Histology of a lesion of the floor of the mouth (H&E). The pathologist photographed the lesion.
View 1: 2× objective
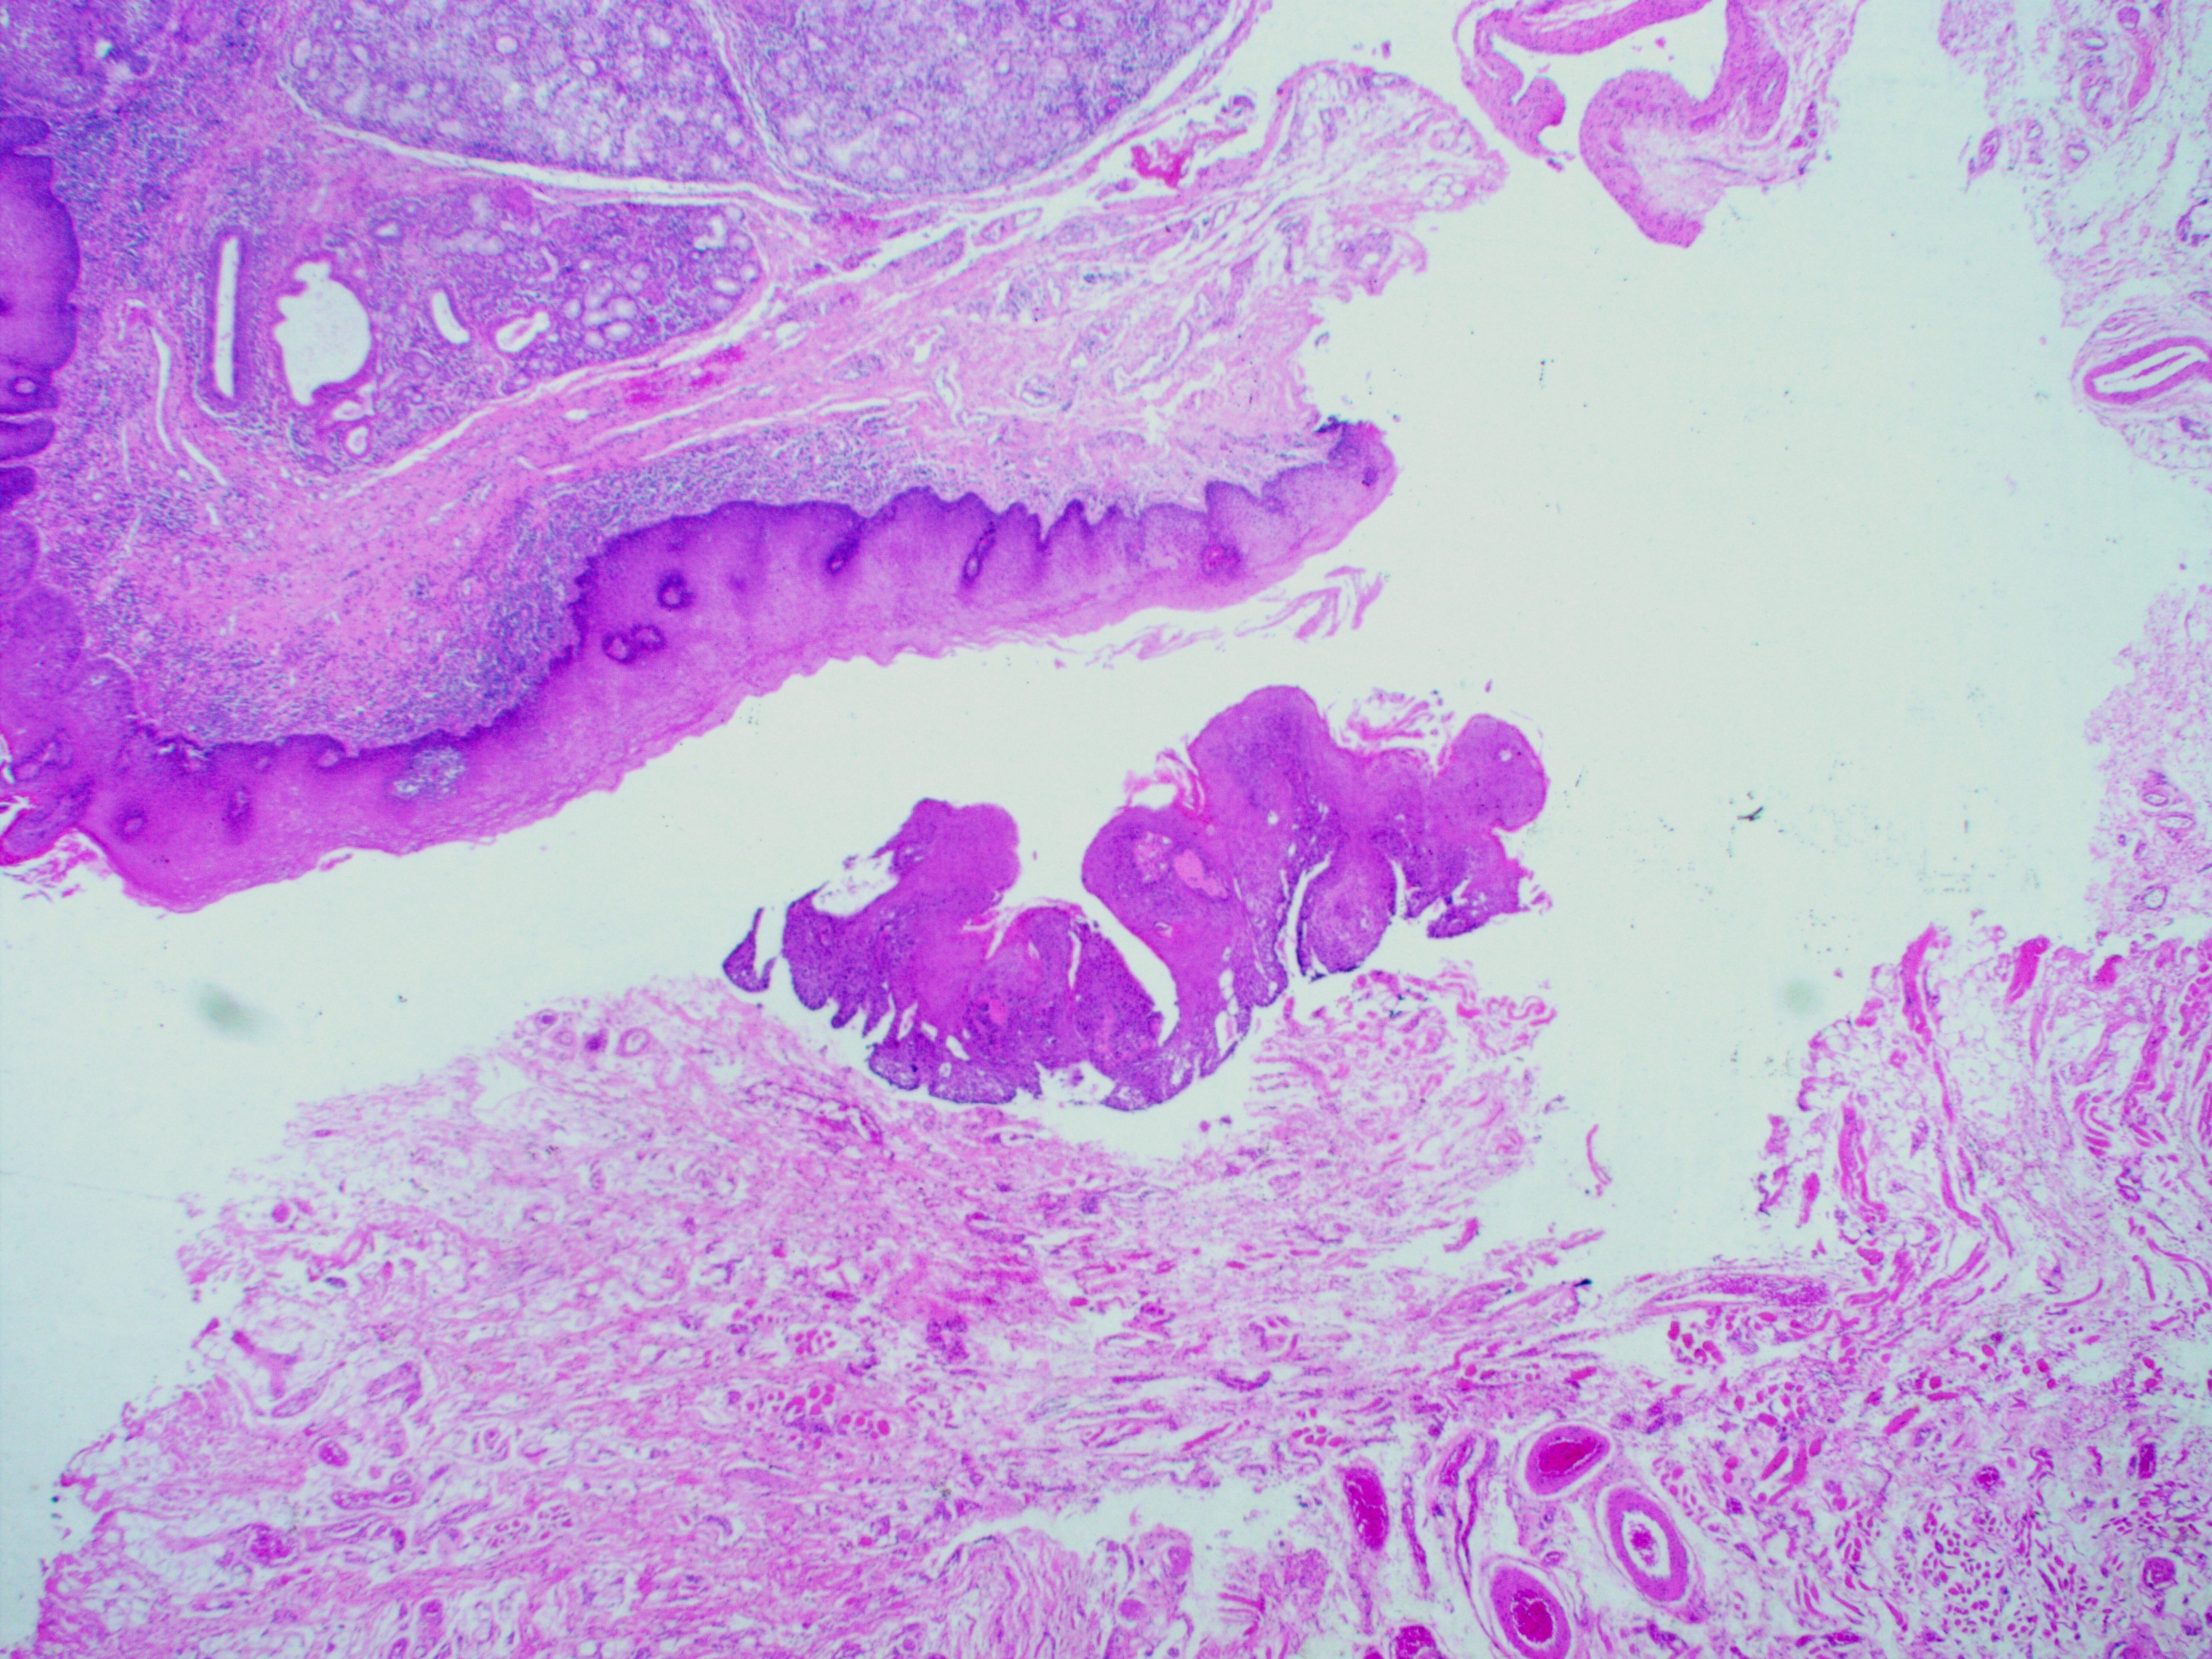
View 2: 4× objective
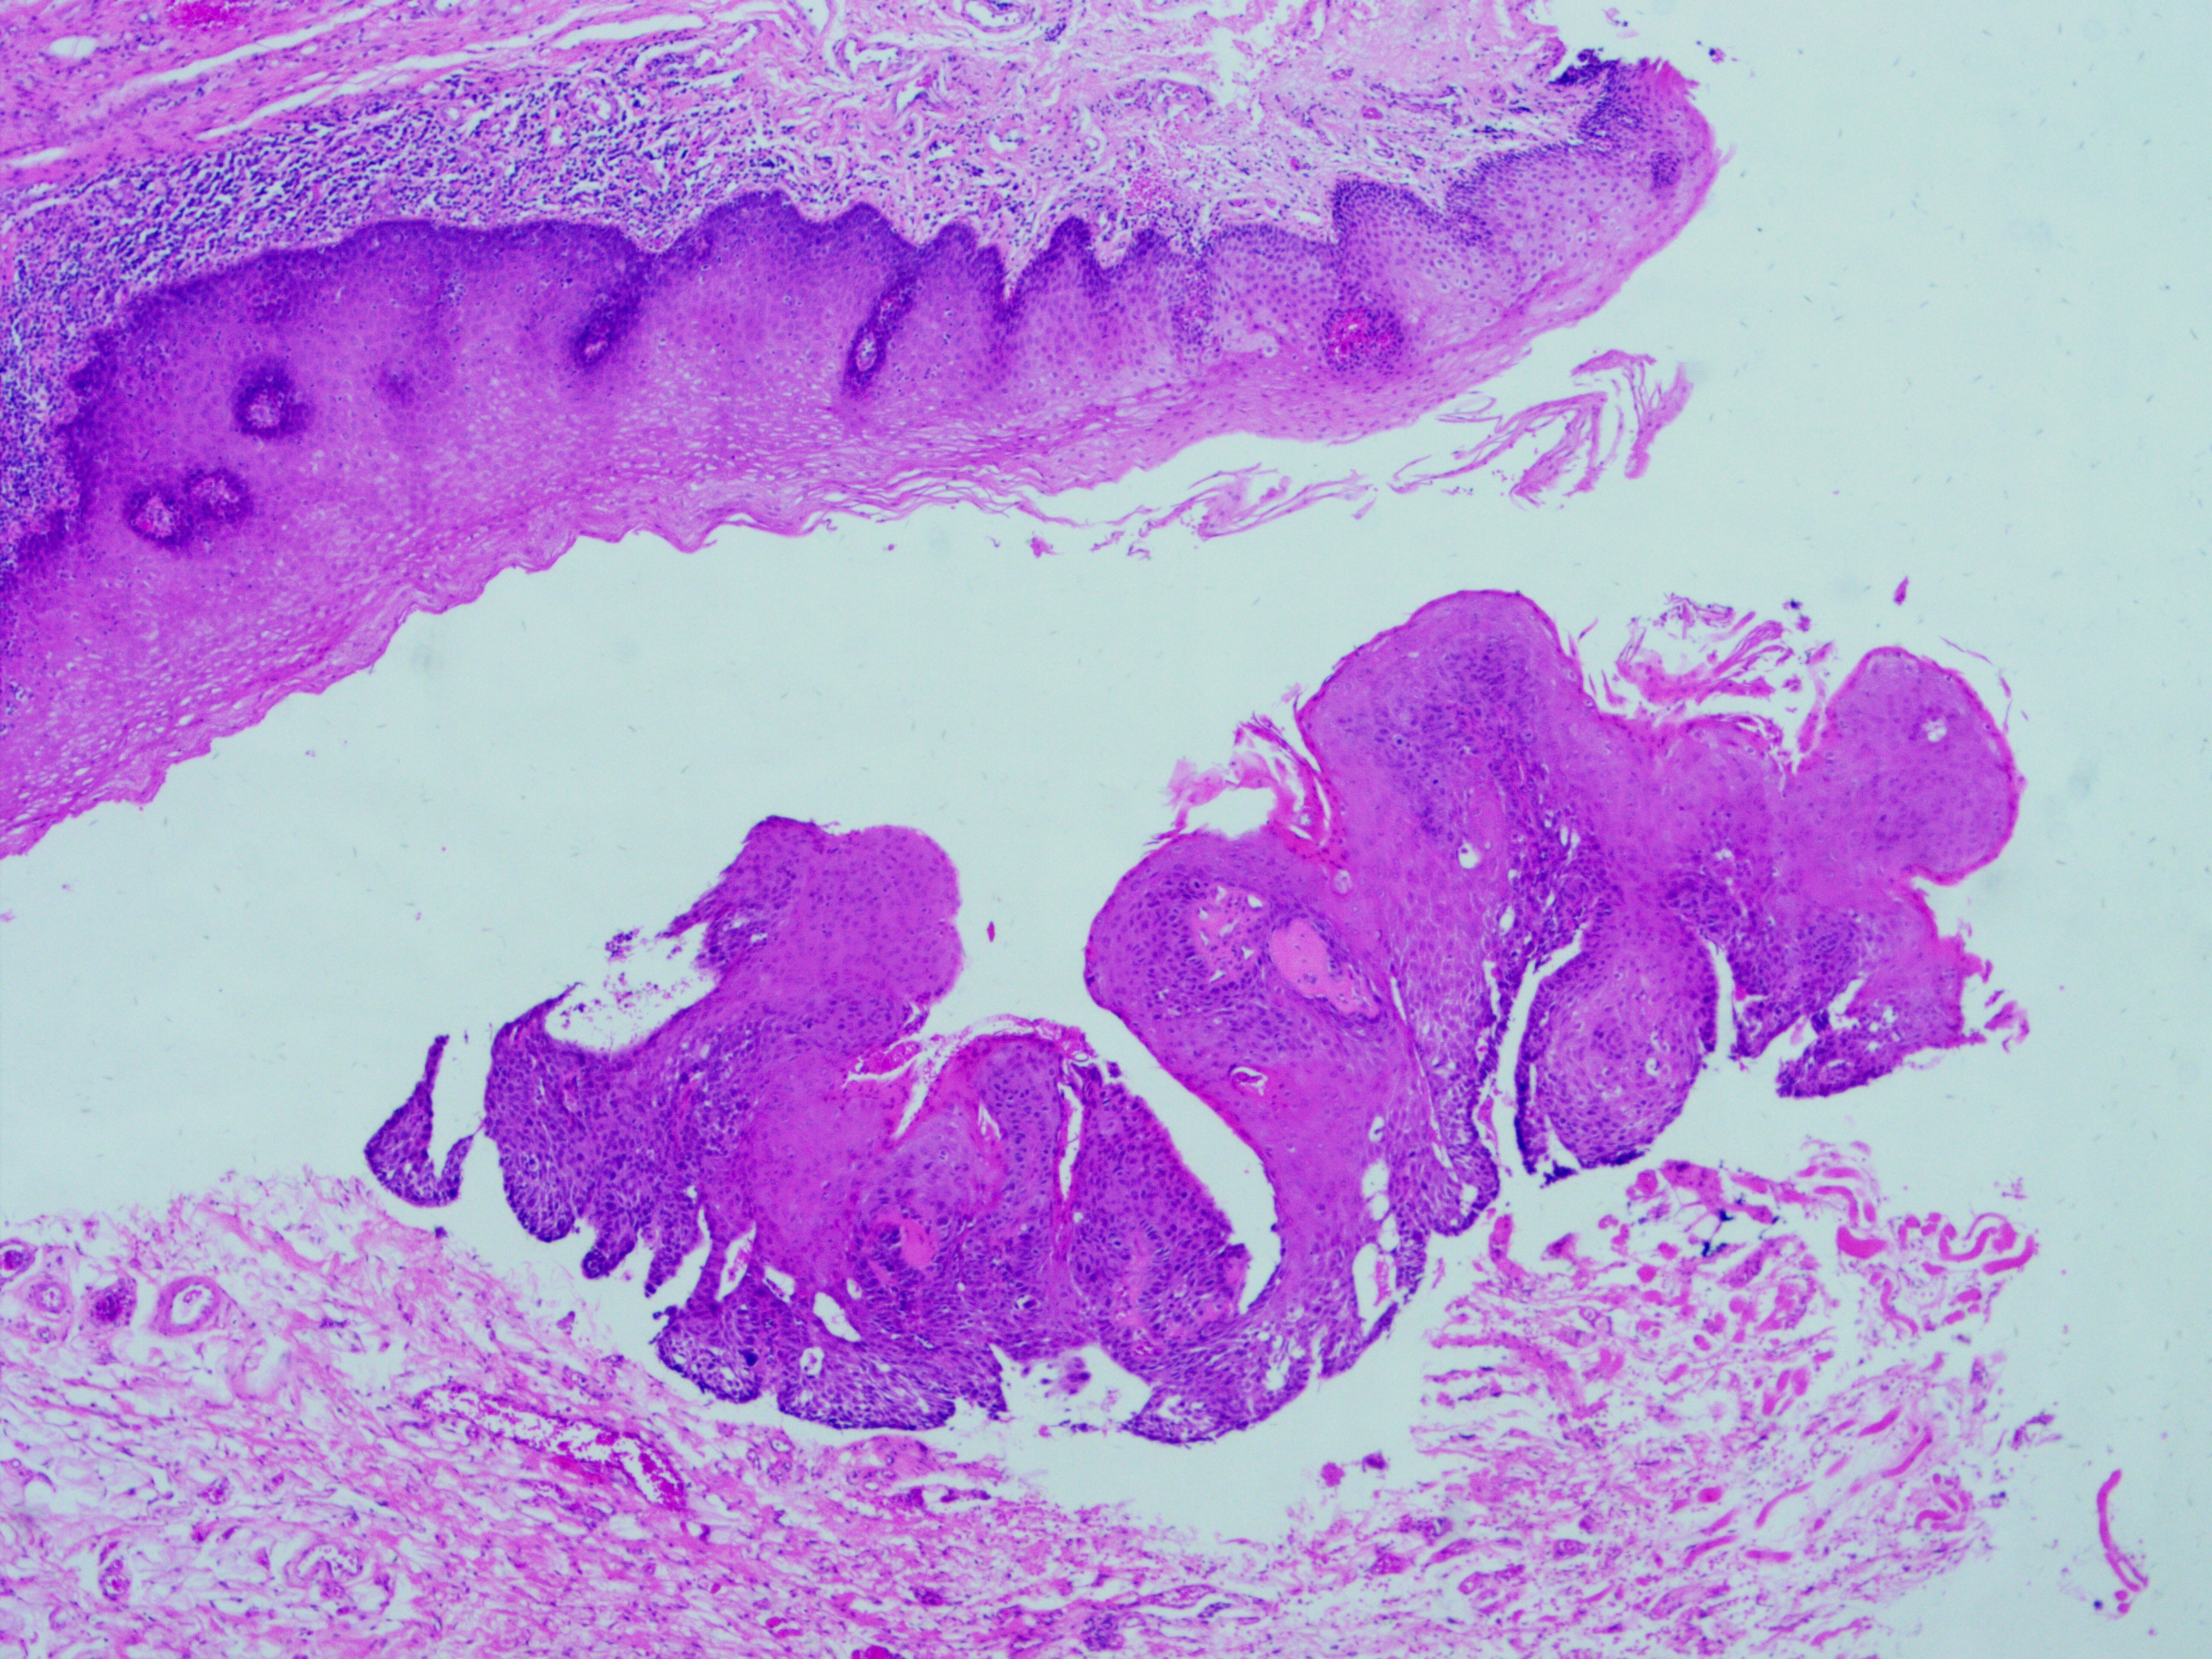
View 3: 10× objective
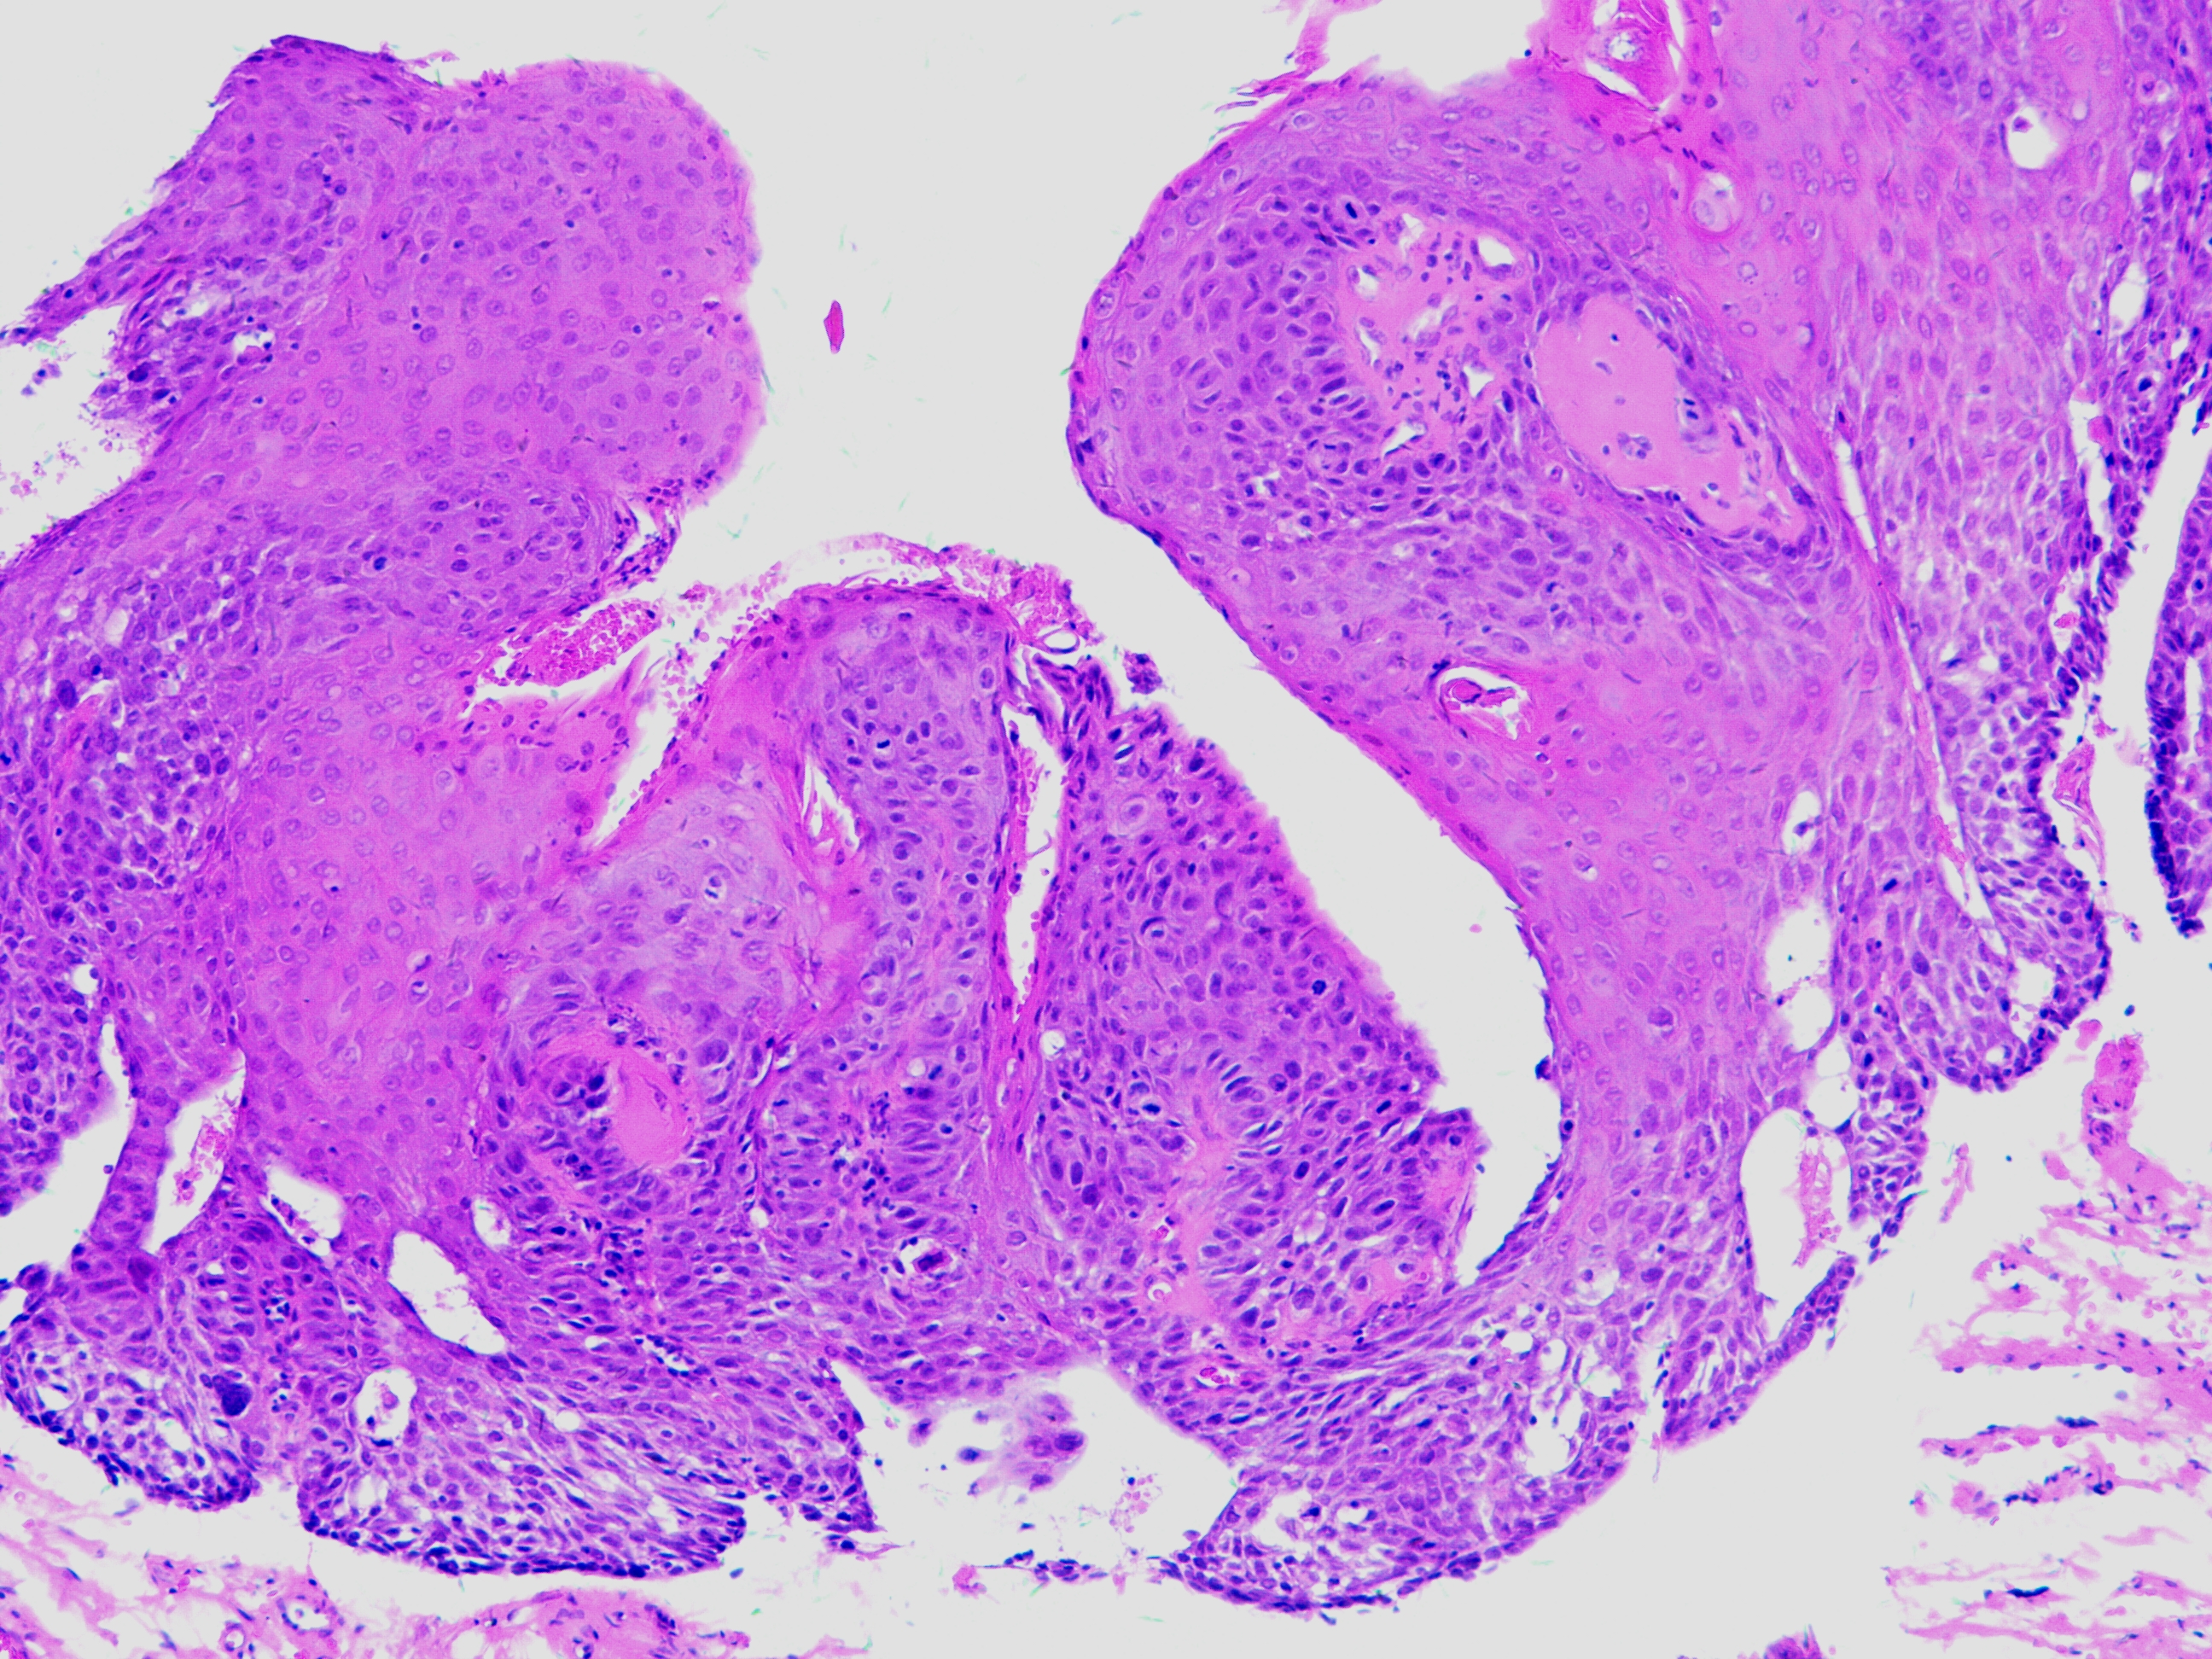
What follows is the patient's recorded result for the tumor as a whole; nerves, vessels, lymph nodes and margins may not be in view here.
The diagnosis is moderately differentiated squamous cell carcinoma of the floor of the mouth. There is no record of perineural invasion, vascular invasion or regional lymph node metastasis. The record gives the resection margin as clear of tumor.